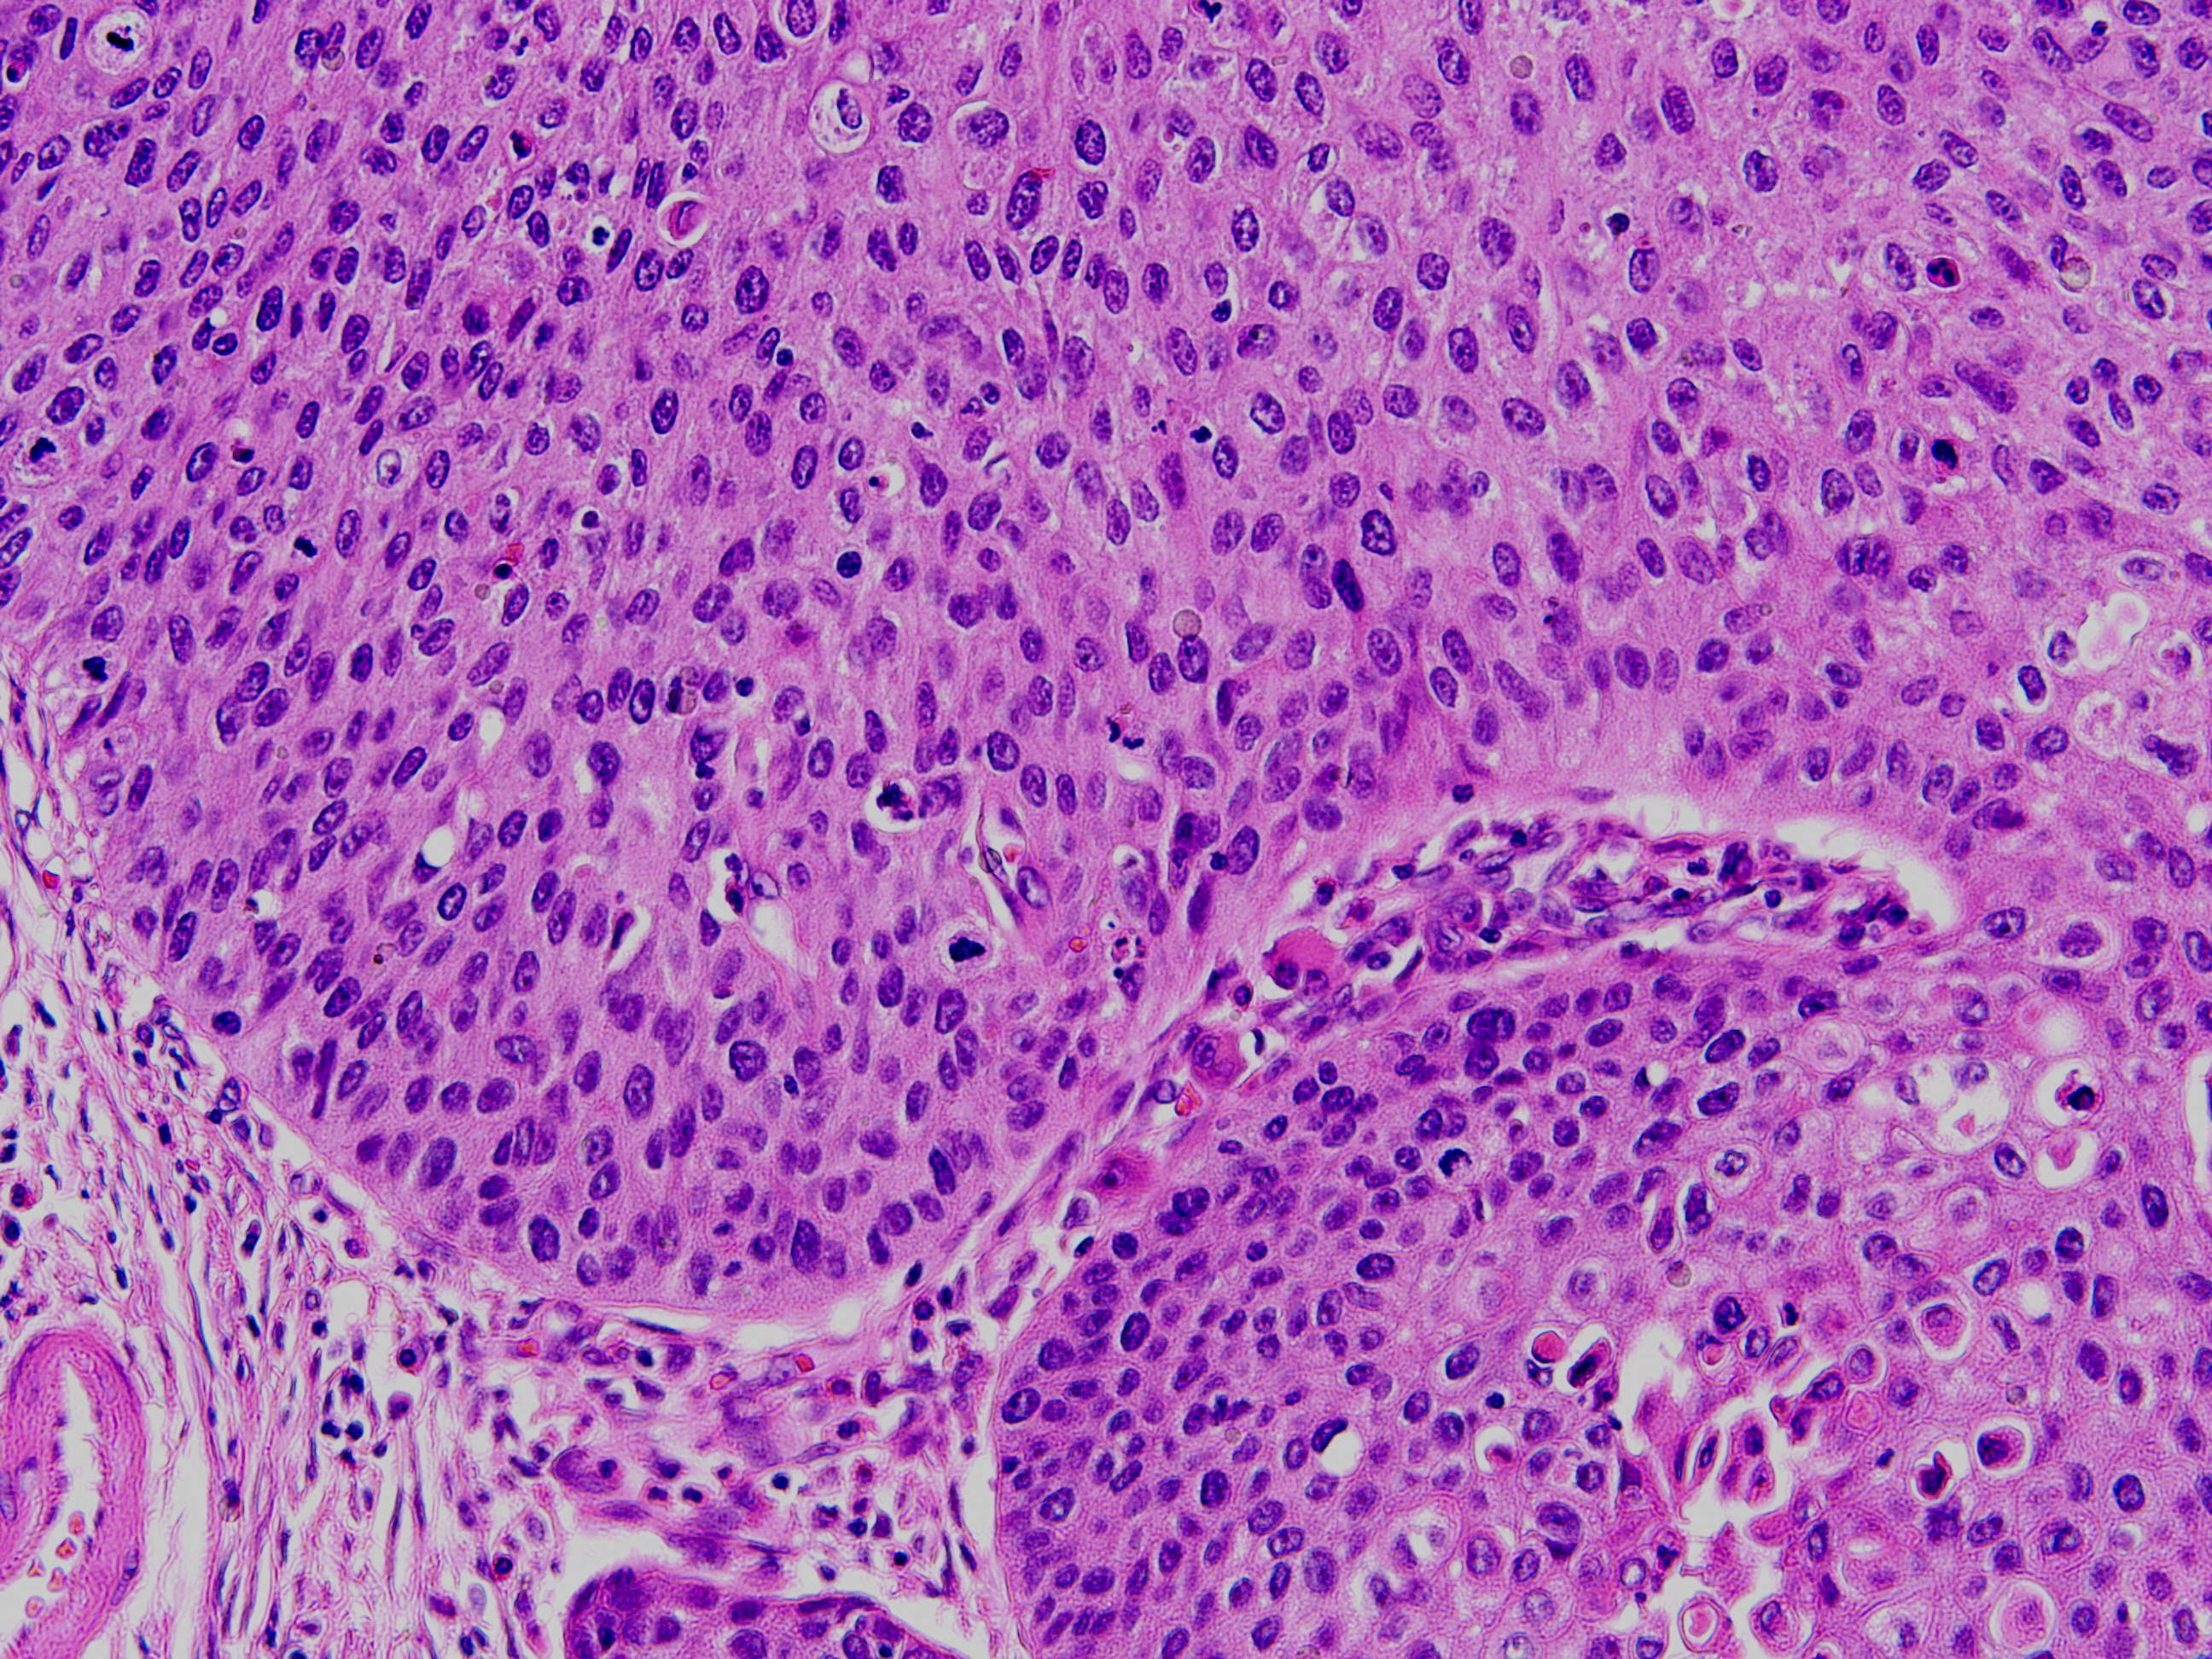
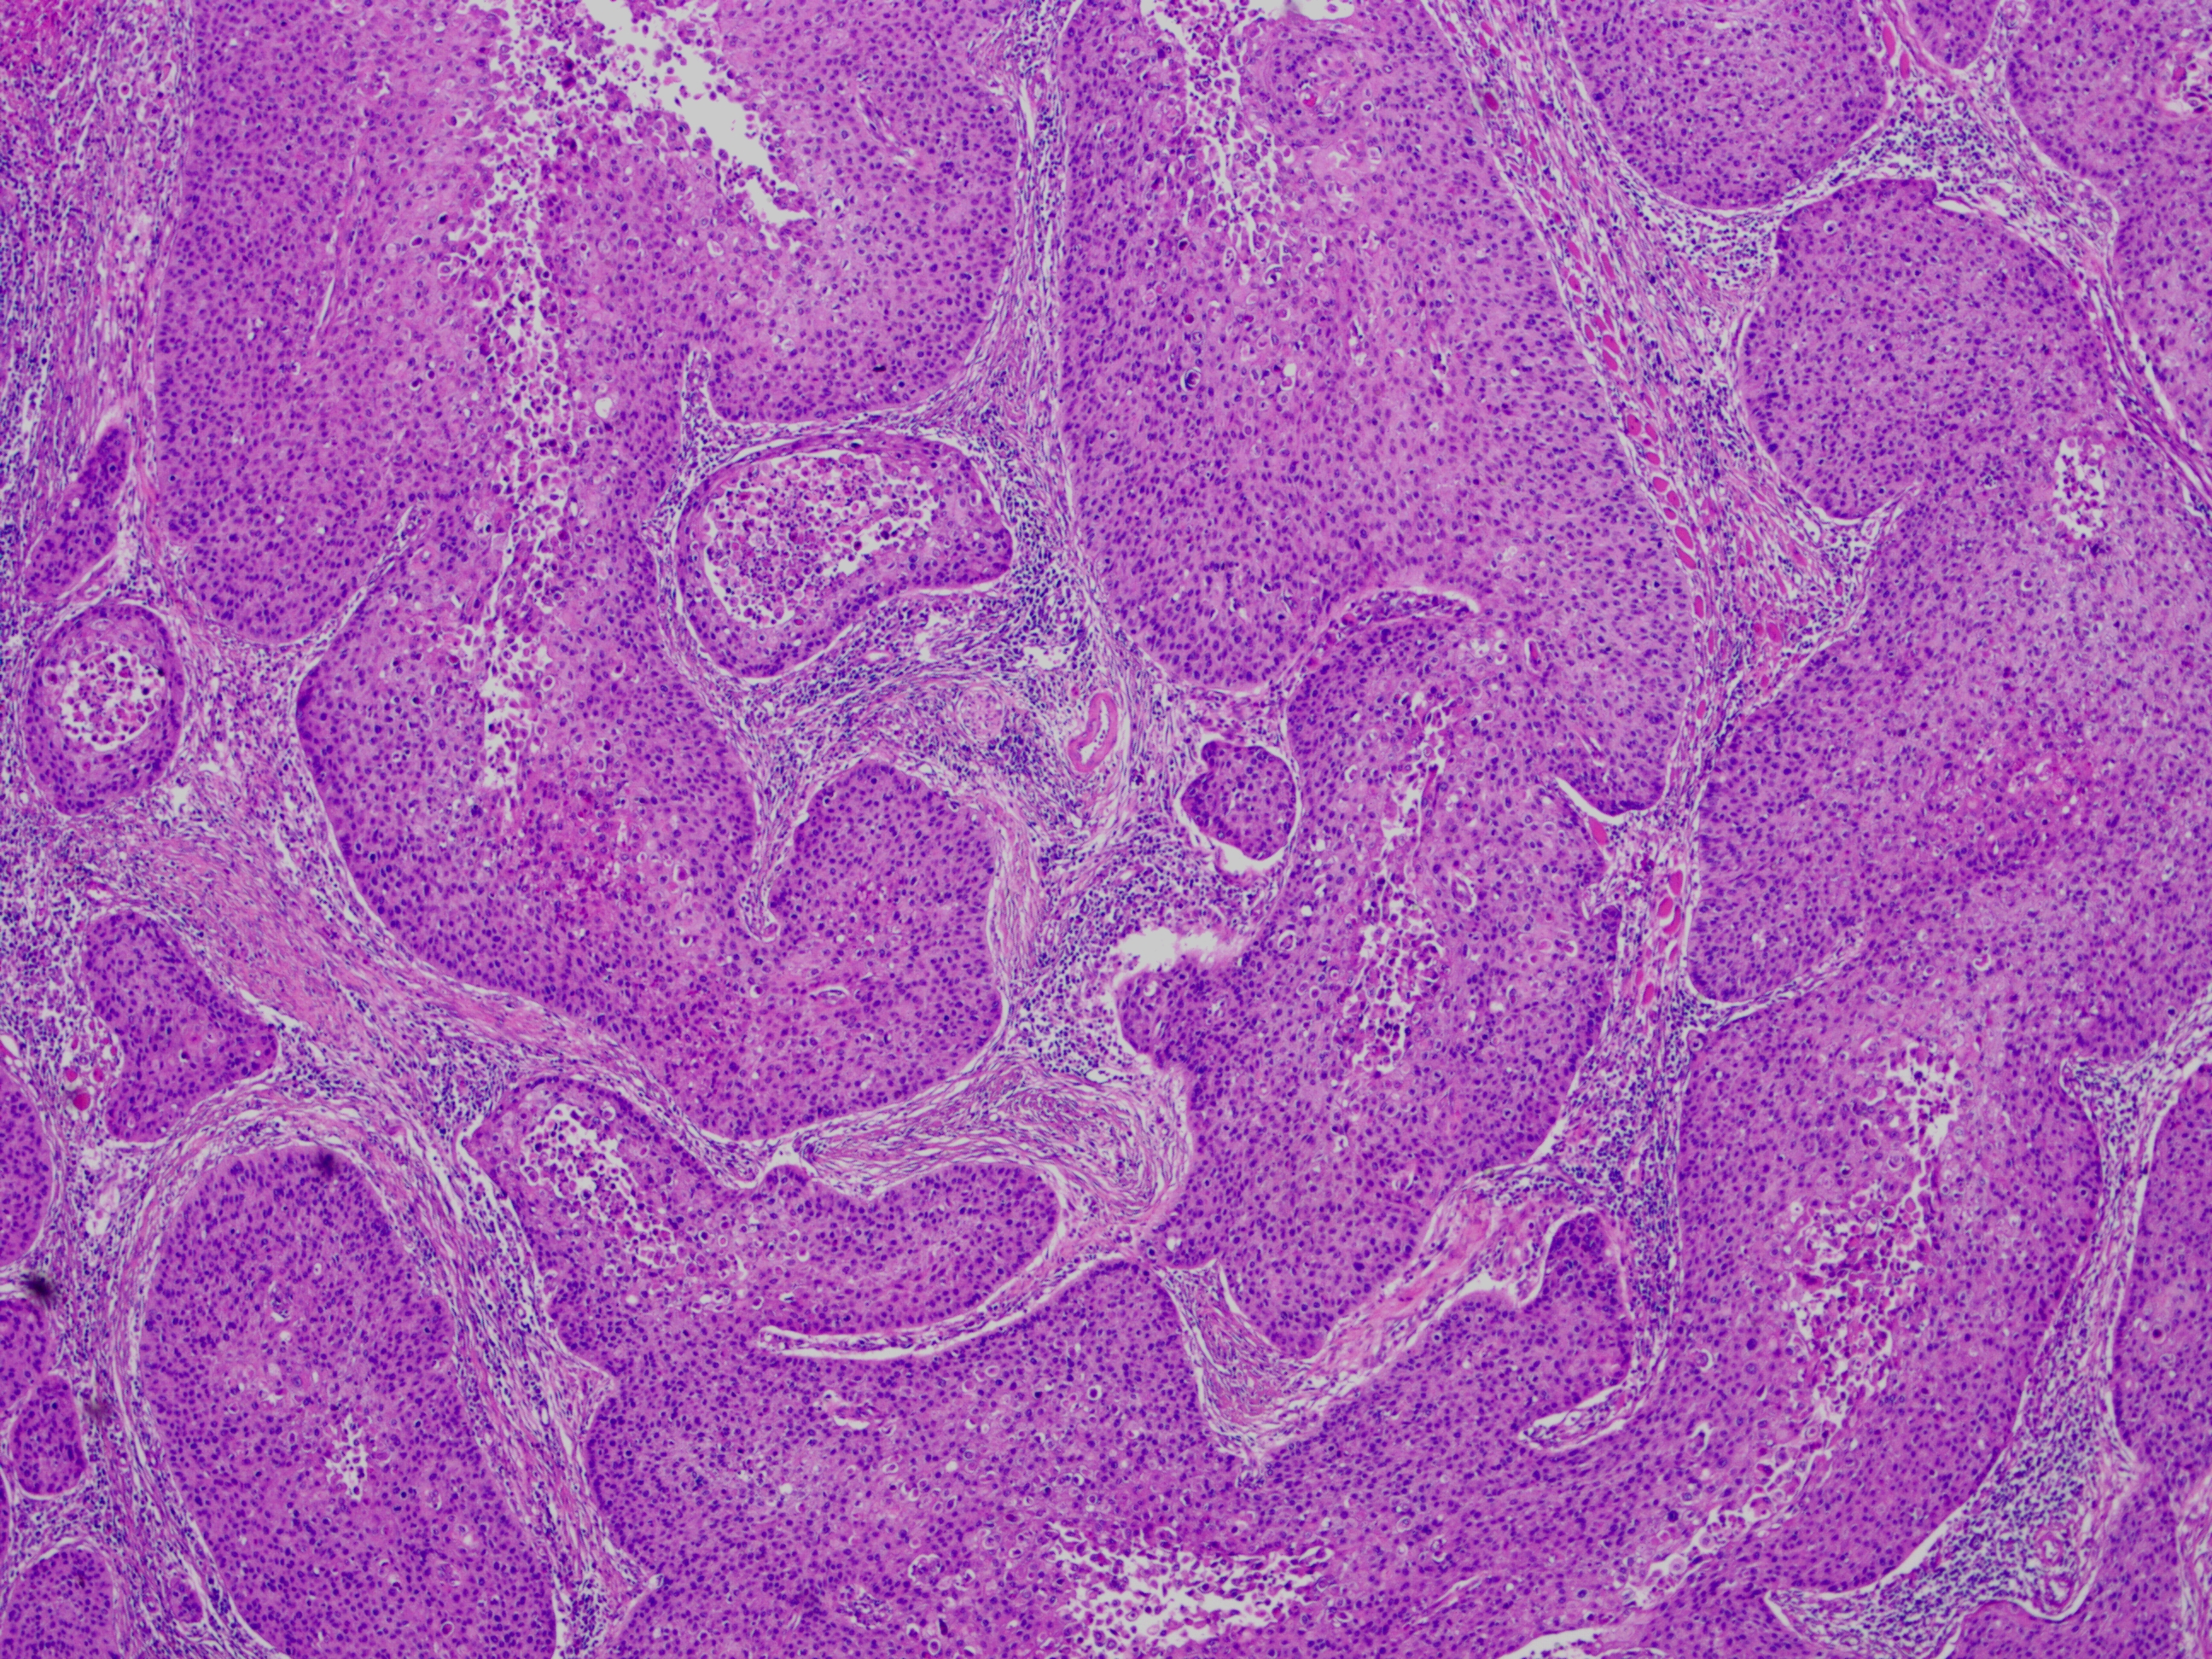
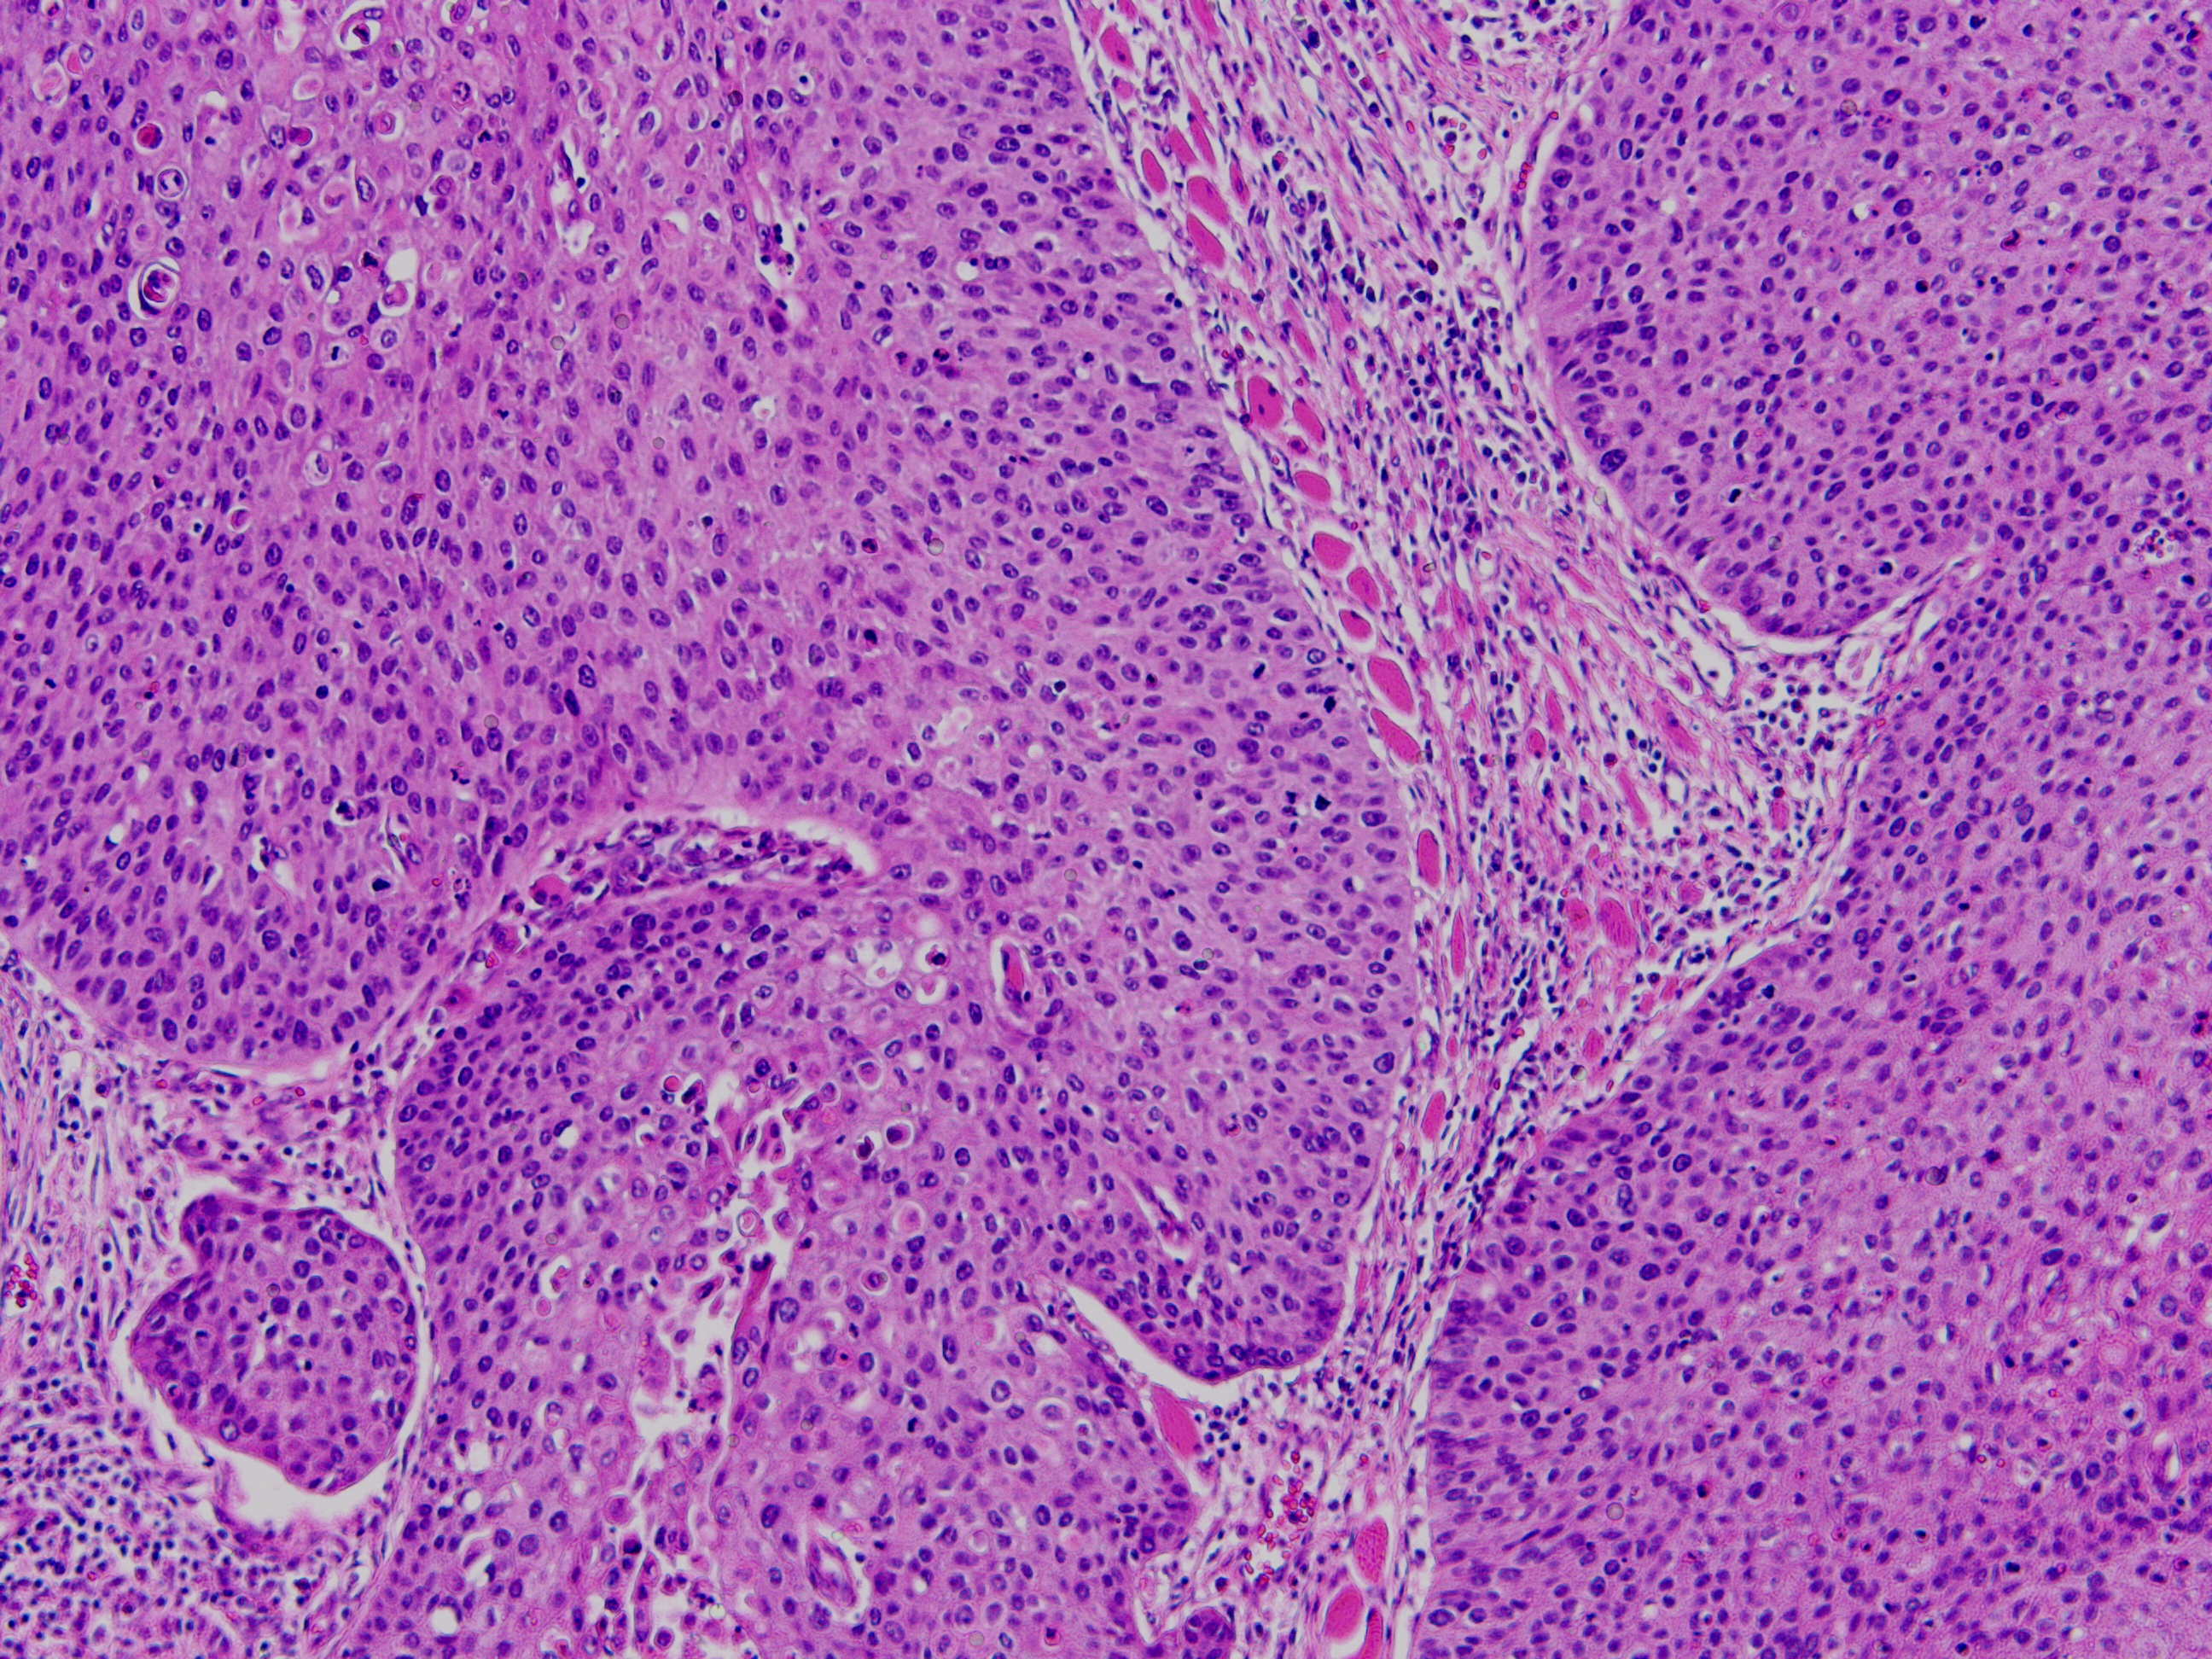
Light microscopy, hematoxylin and eosin stain, tissue from the tongue. In view is the center of the lesion at ×200, ×40 and ×100, in that order.
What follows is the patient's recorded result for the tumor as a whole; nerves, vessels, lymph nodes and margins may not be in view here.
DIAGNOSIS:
Squamous cell carcinoma, moderately differentiated.
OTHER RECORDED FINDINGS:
The record notes vascular invasion and metastasis to head and neck lymph nodes. There is no record of perineural invasion. The record gives the resection margin as clear of tumor.